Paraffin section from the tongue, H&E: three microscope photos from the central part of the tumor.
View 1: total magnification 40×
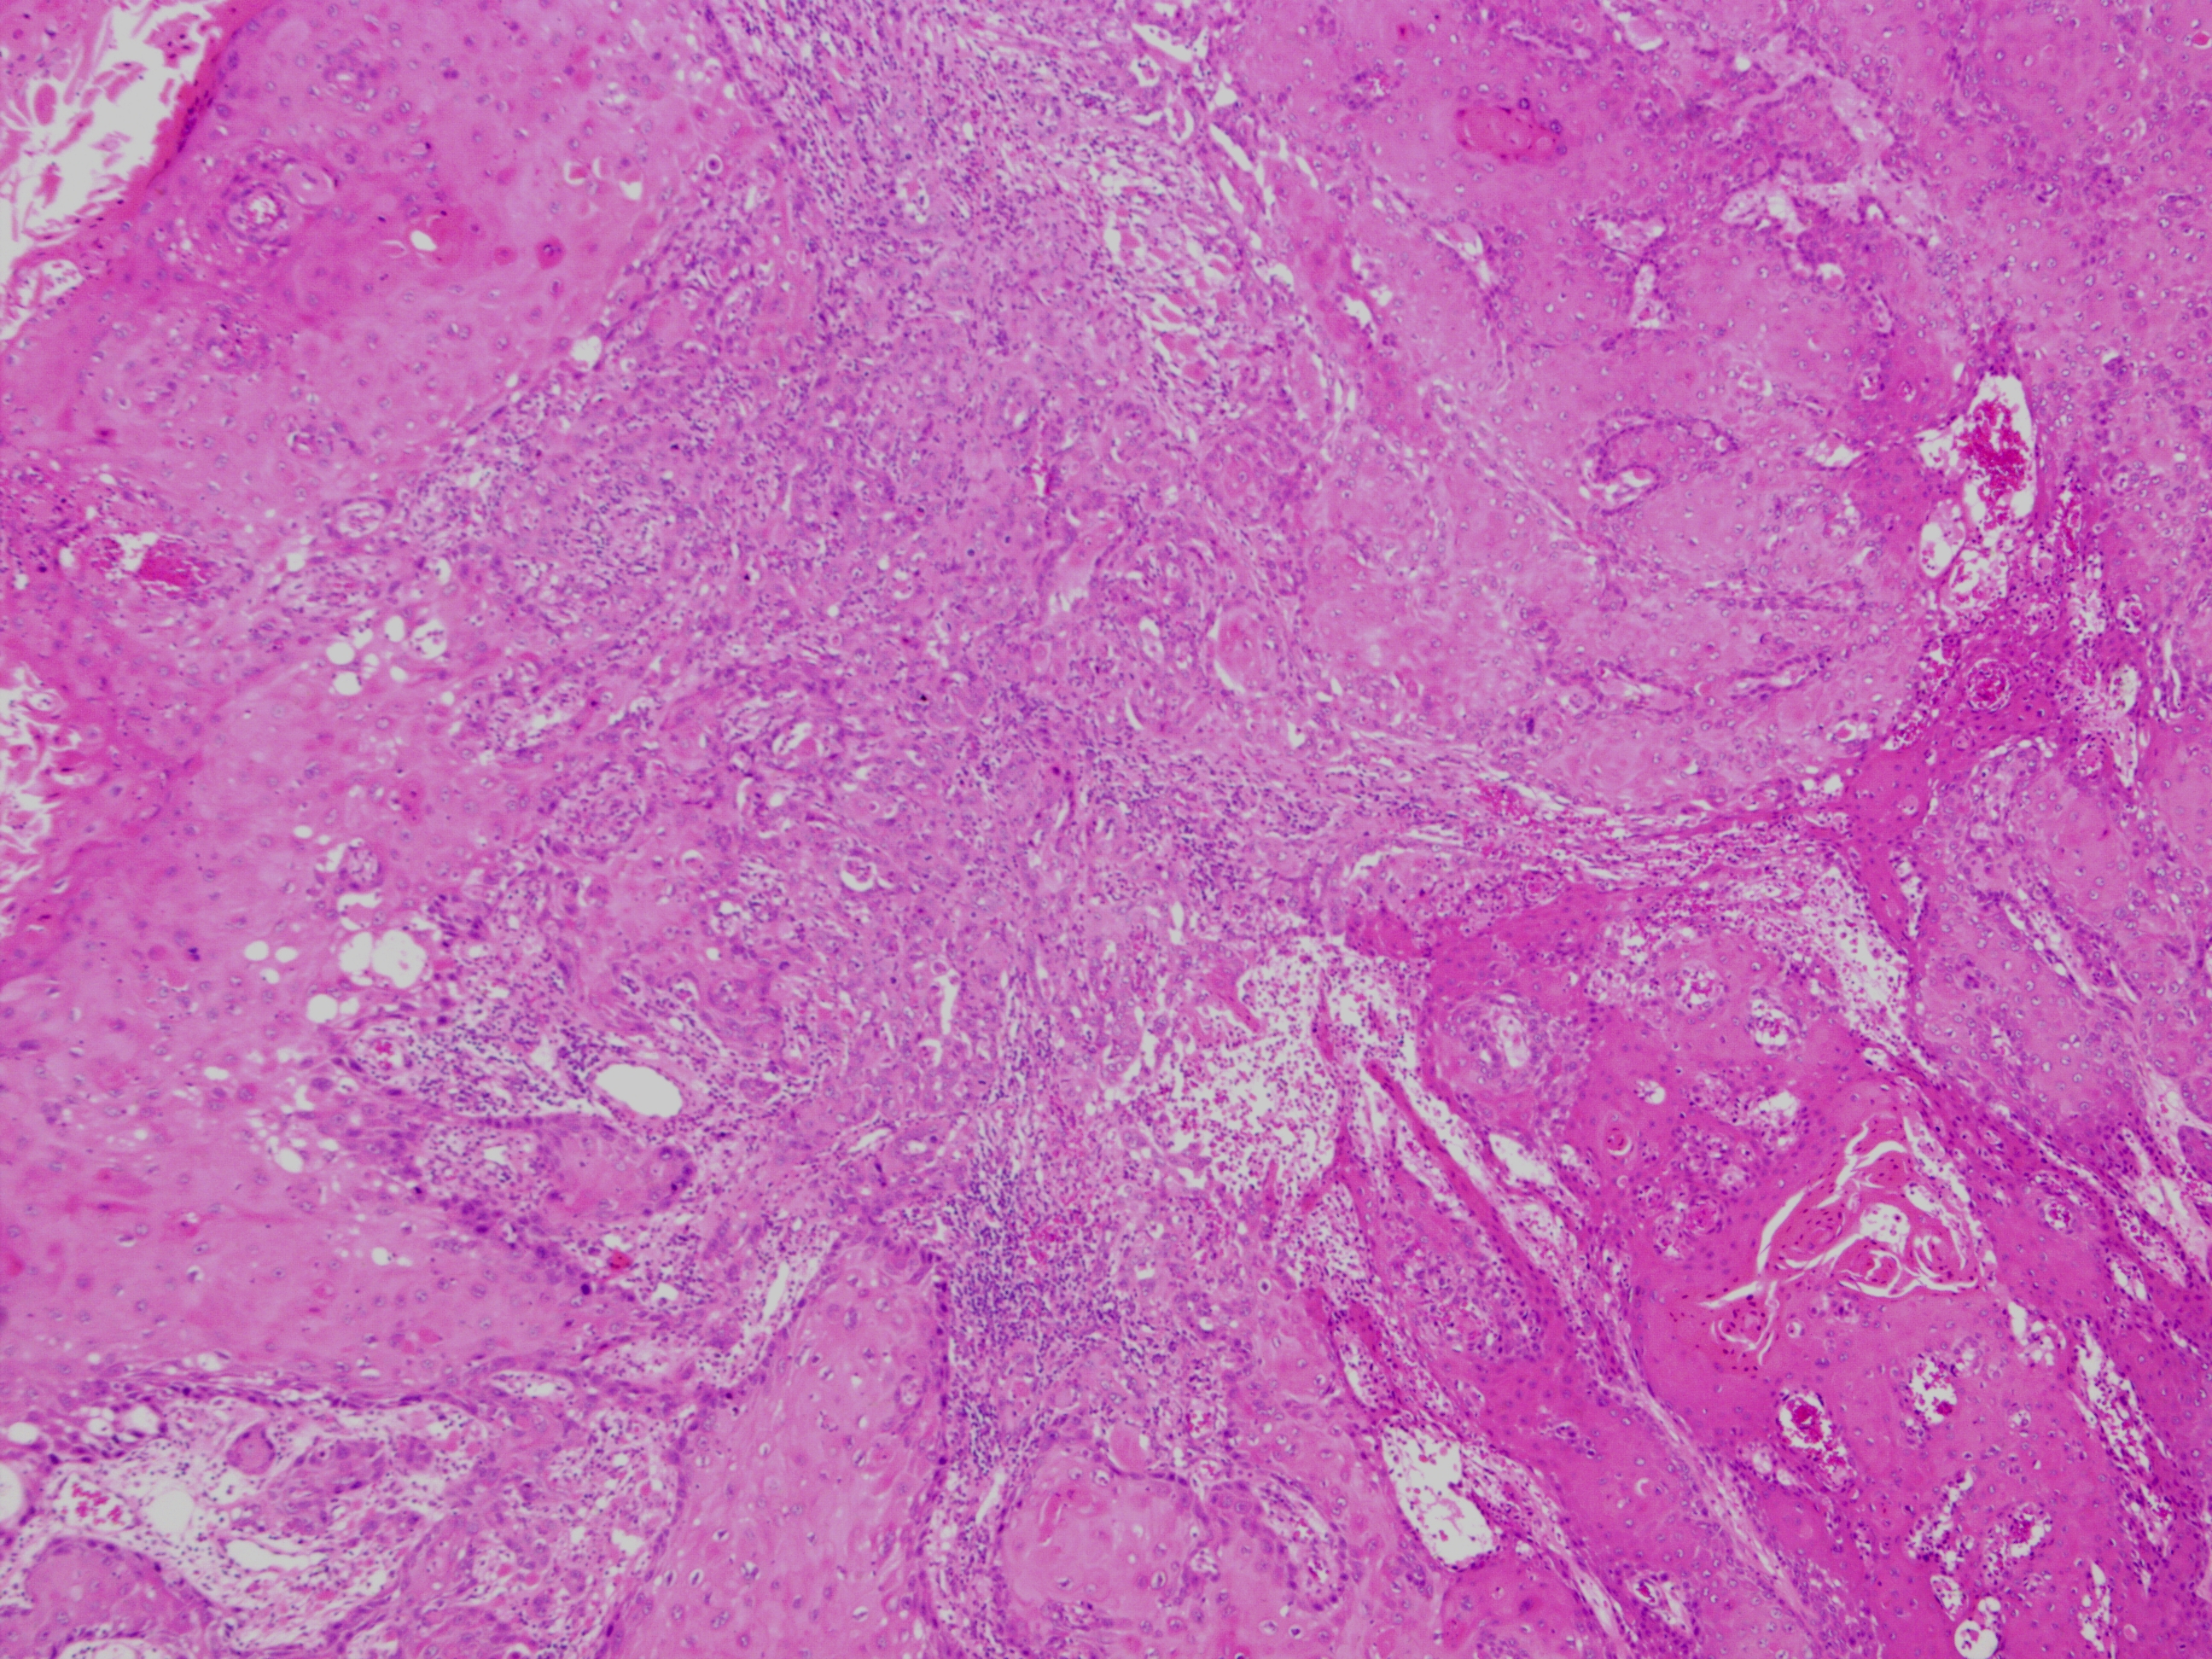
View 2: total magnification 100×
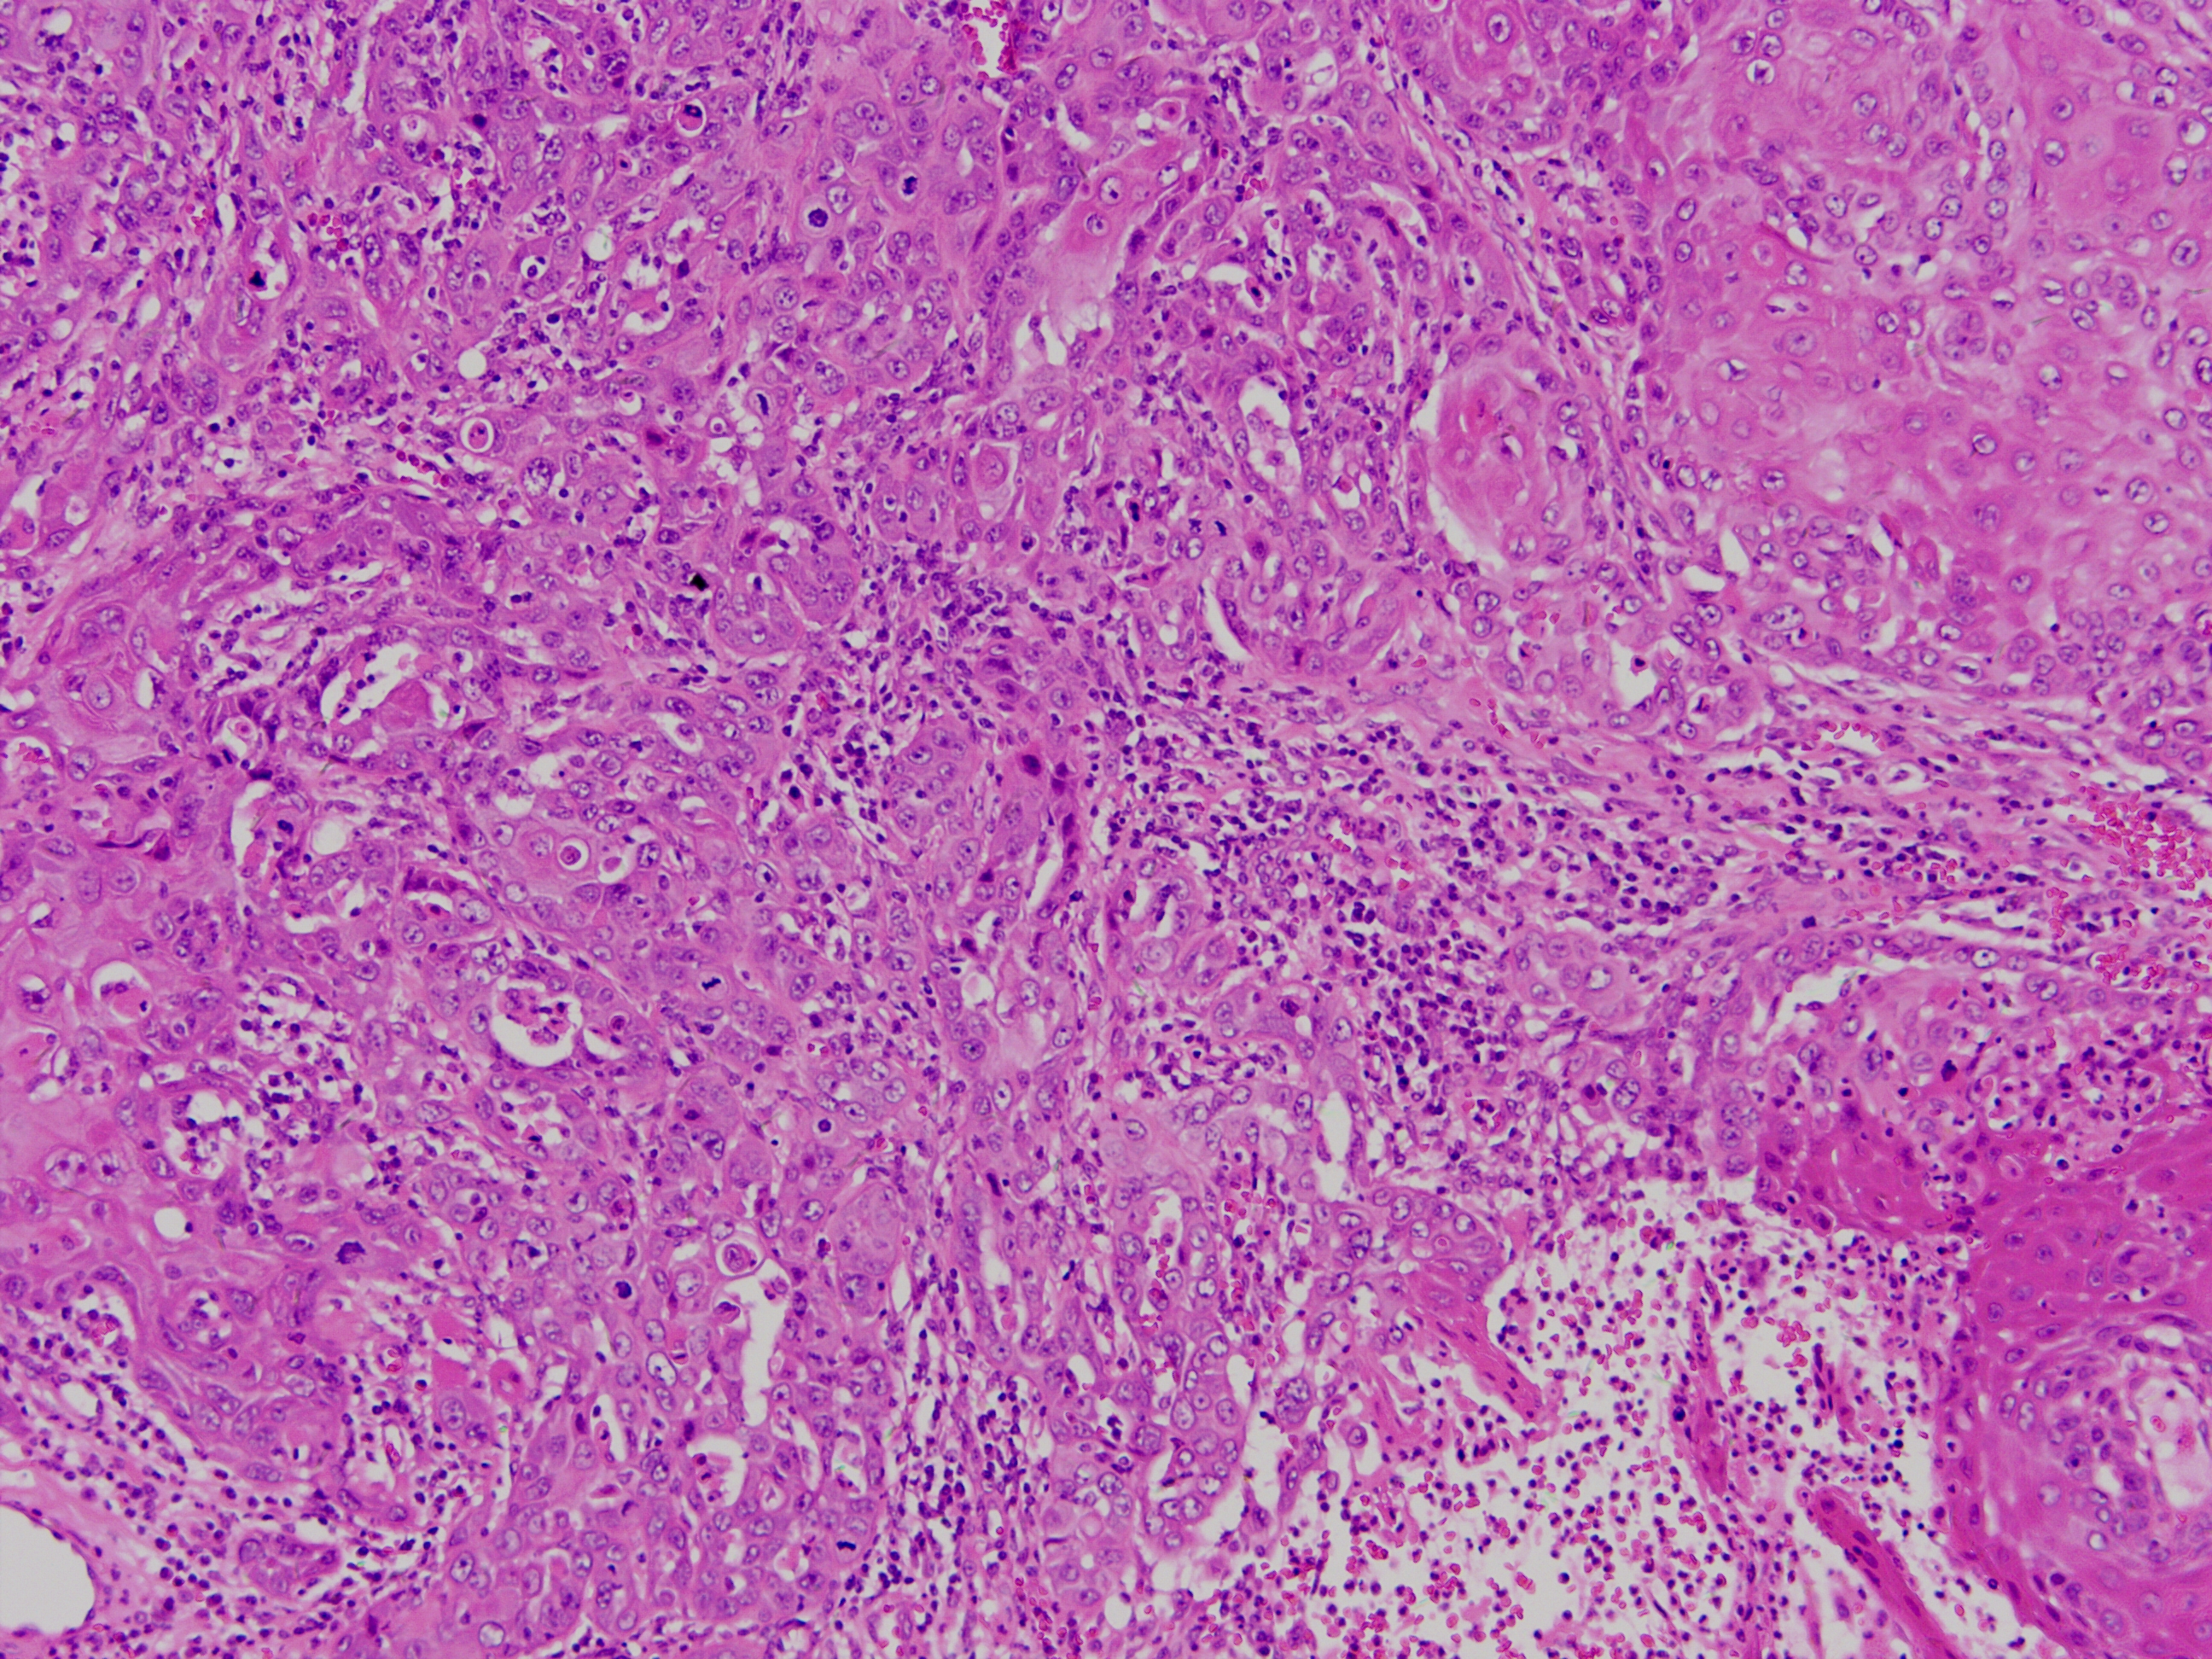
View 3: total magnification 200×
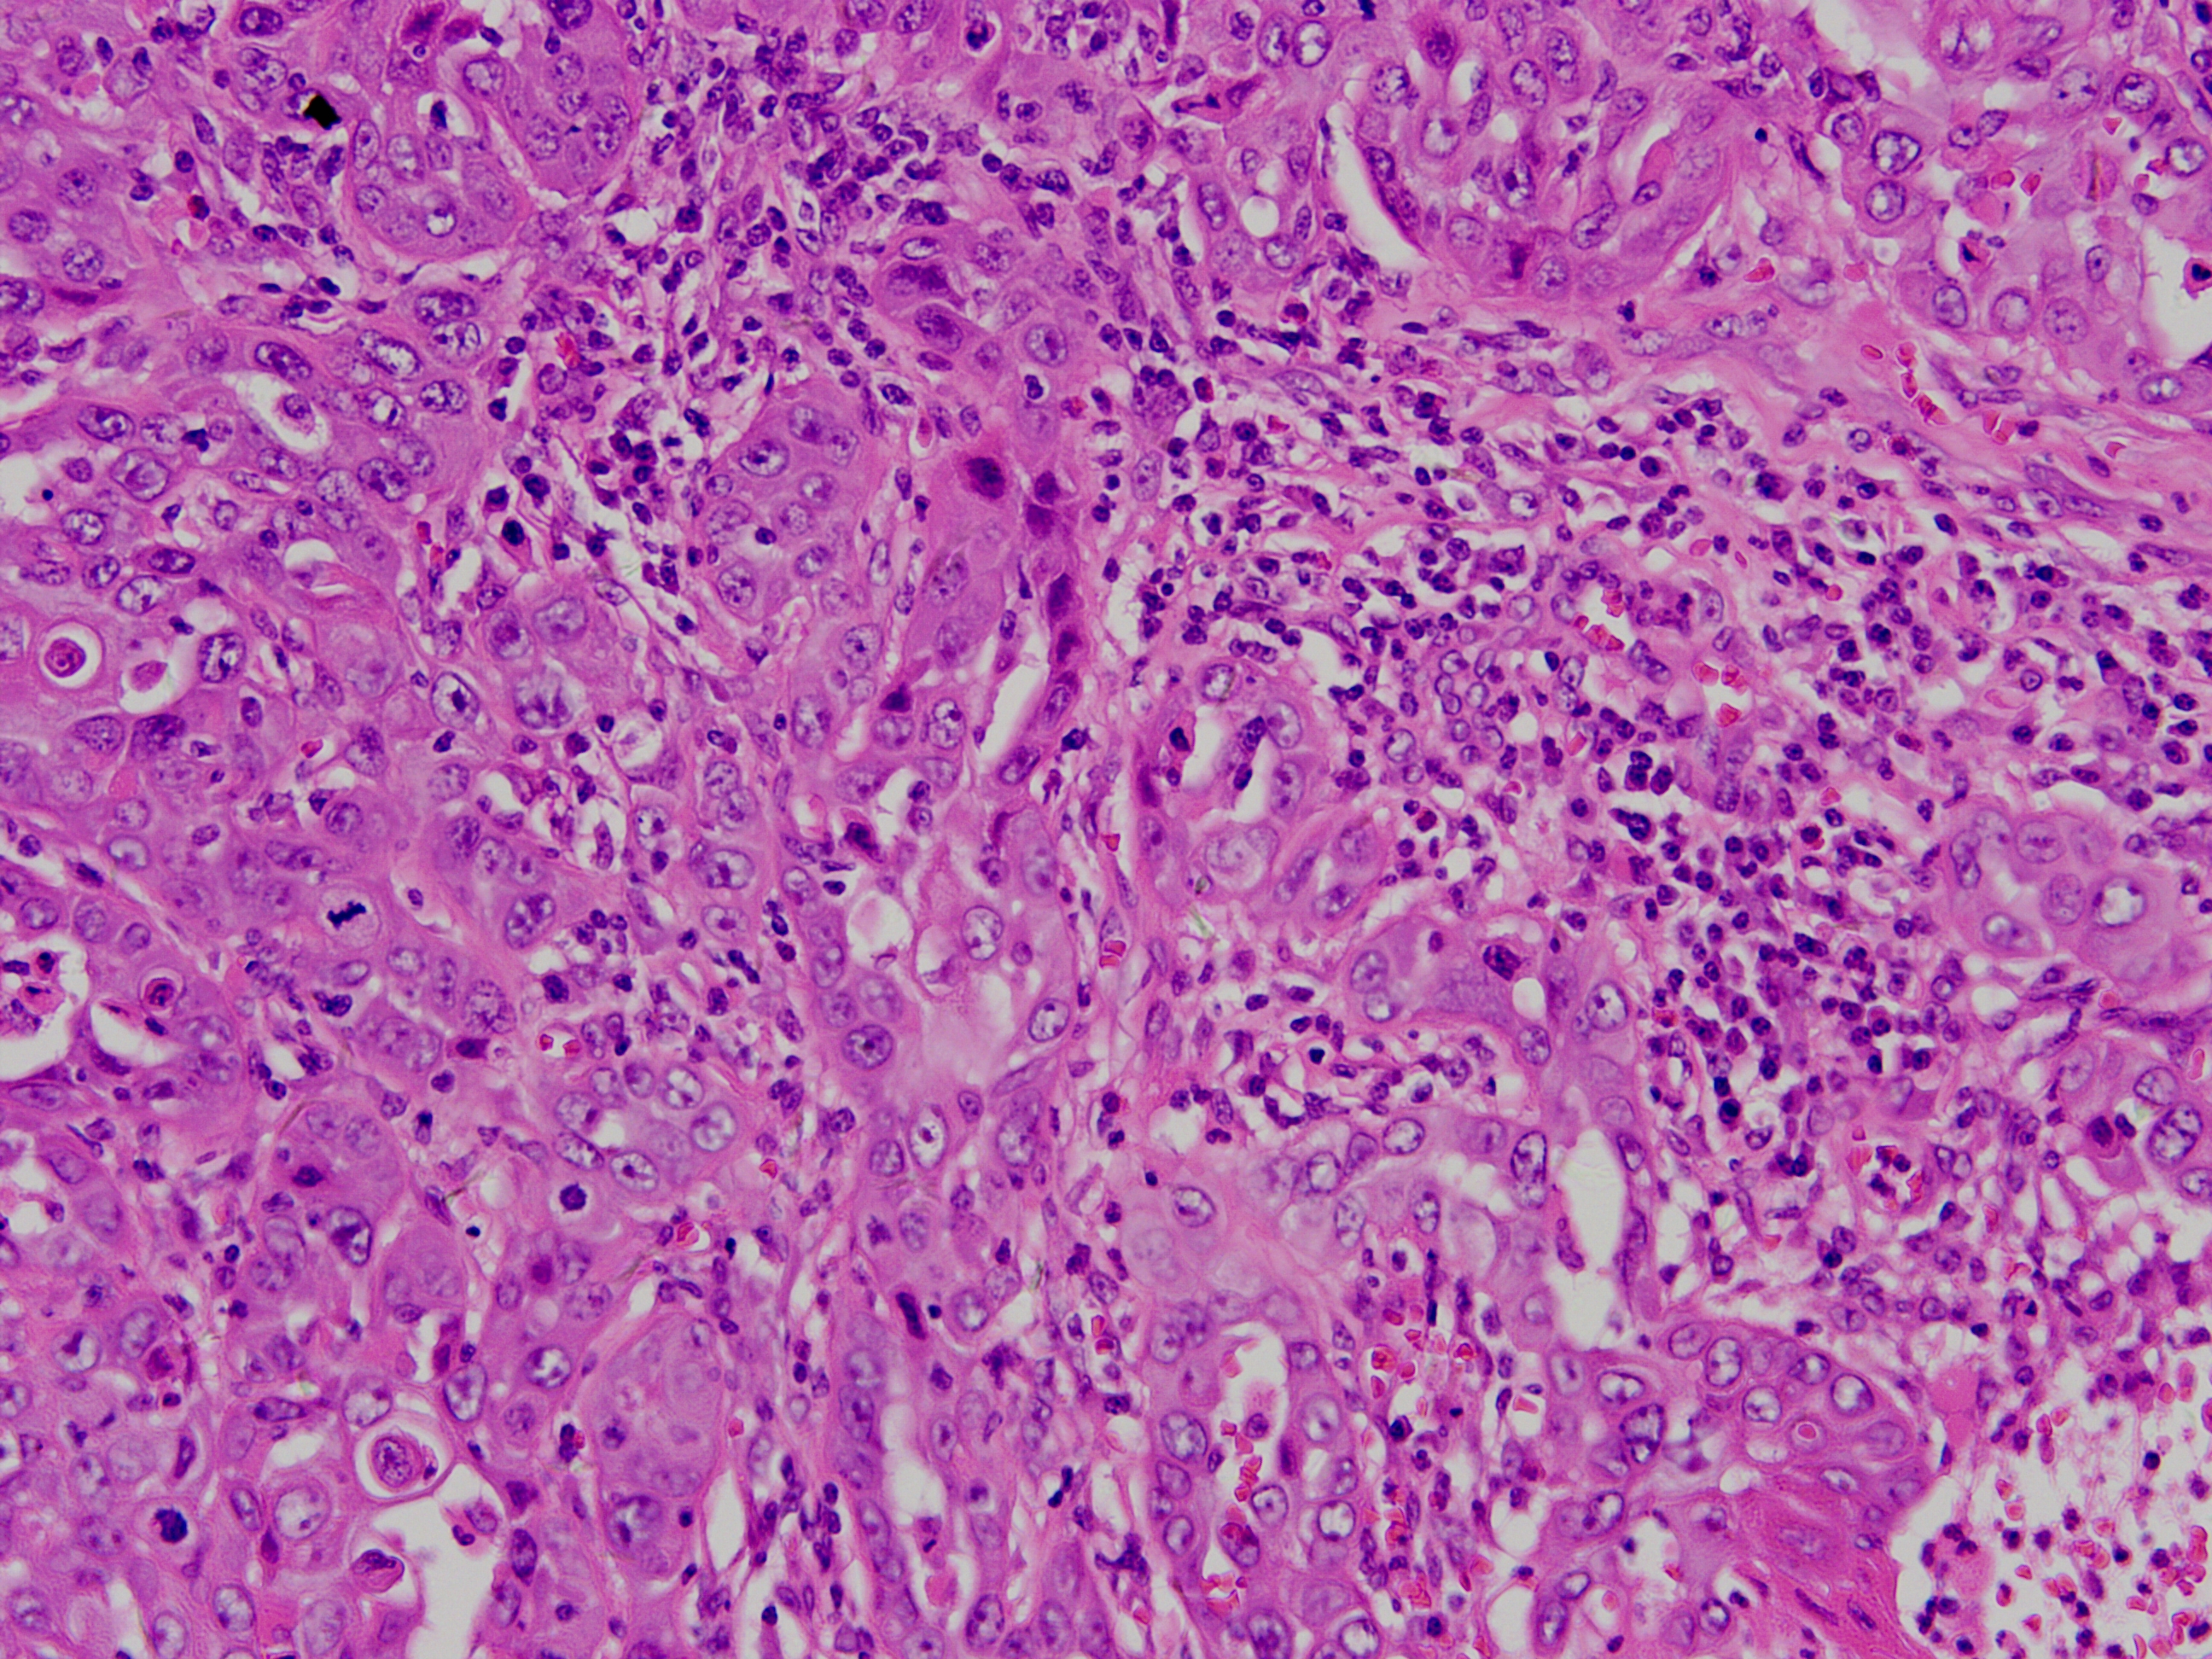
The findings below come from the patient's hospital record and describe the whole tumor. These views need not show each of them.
Diagnosis: squamous cell carcinoma
Histologic grade: well differentiated
Vascular invasion: not noted
Perineural invasion (PNI): not noted
Regional lymph node metastasis: noted
Surgical margin: clear of tumor